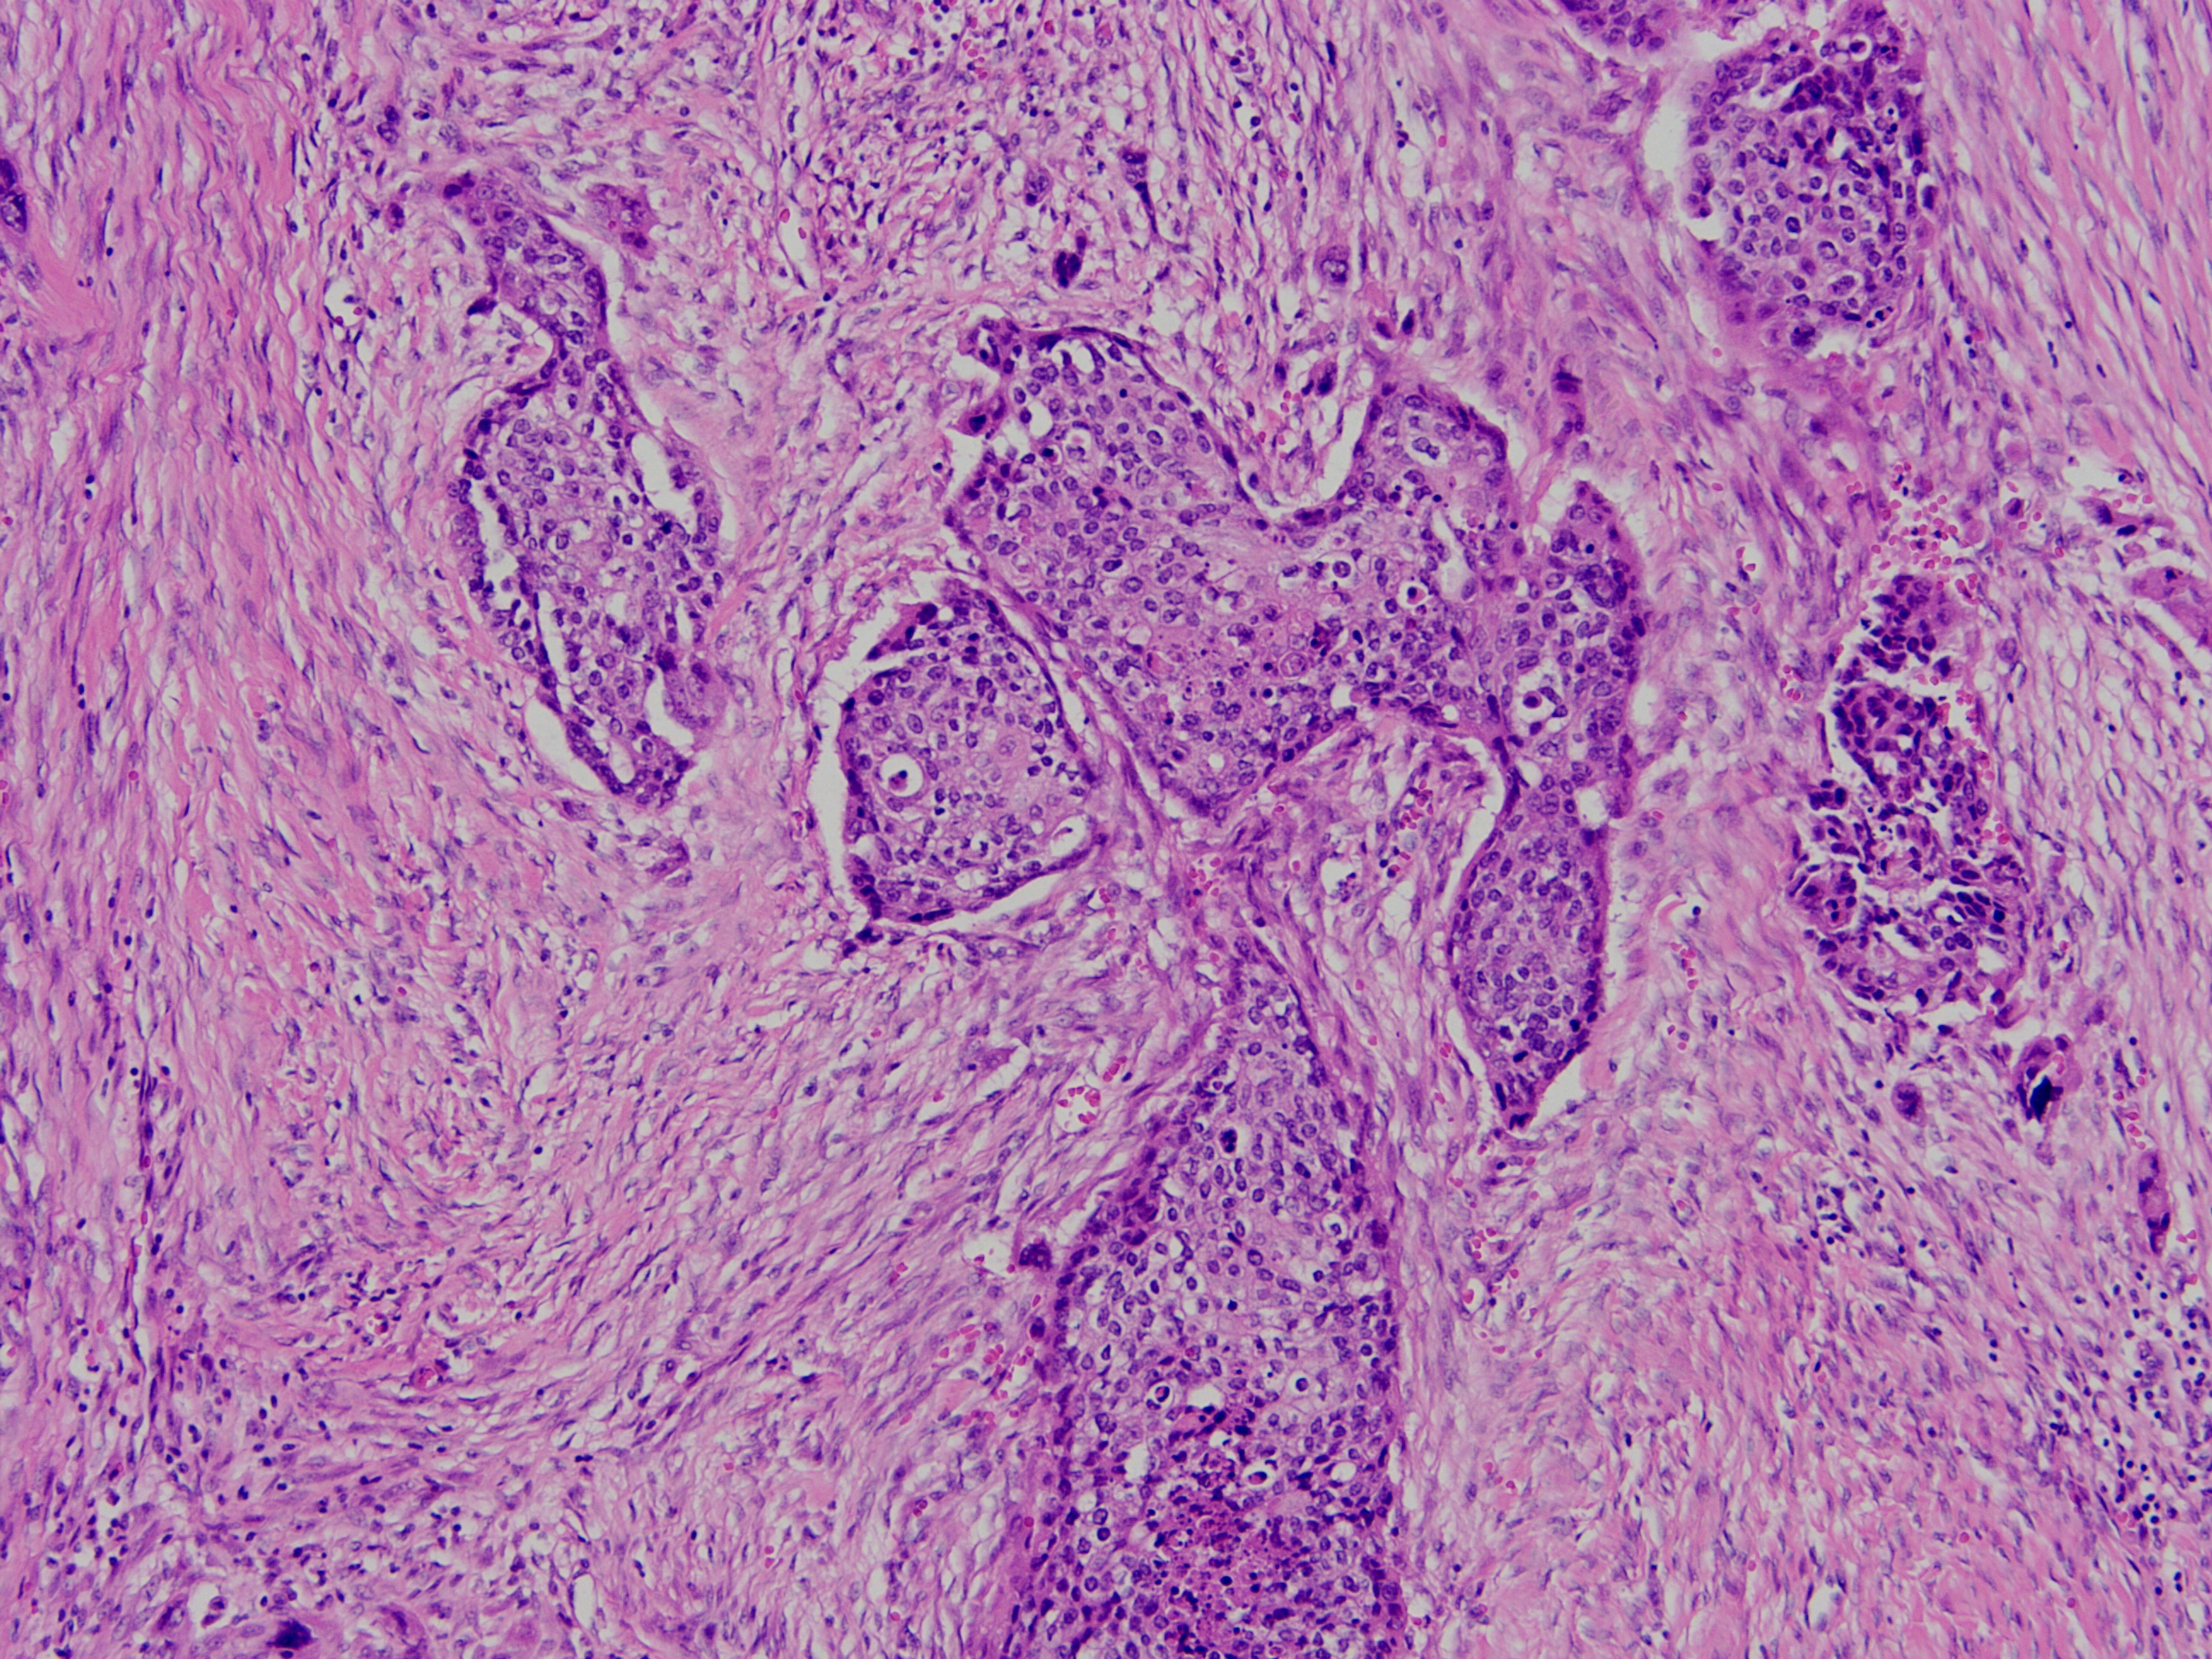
View 1: 10x objective.
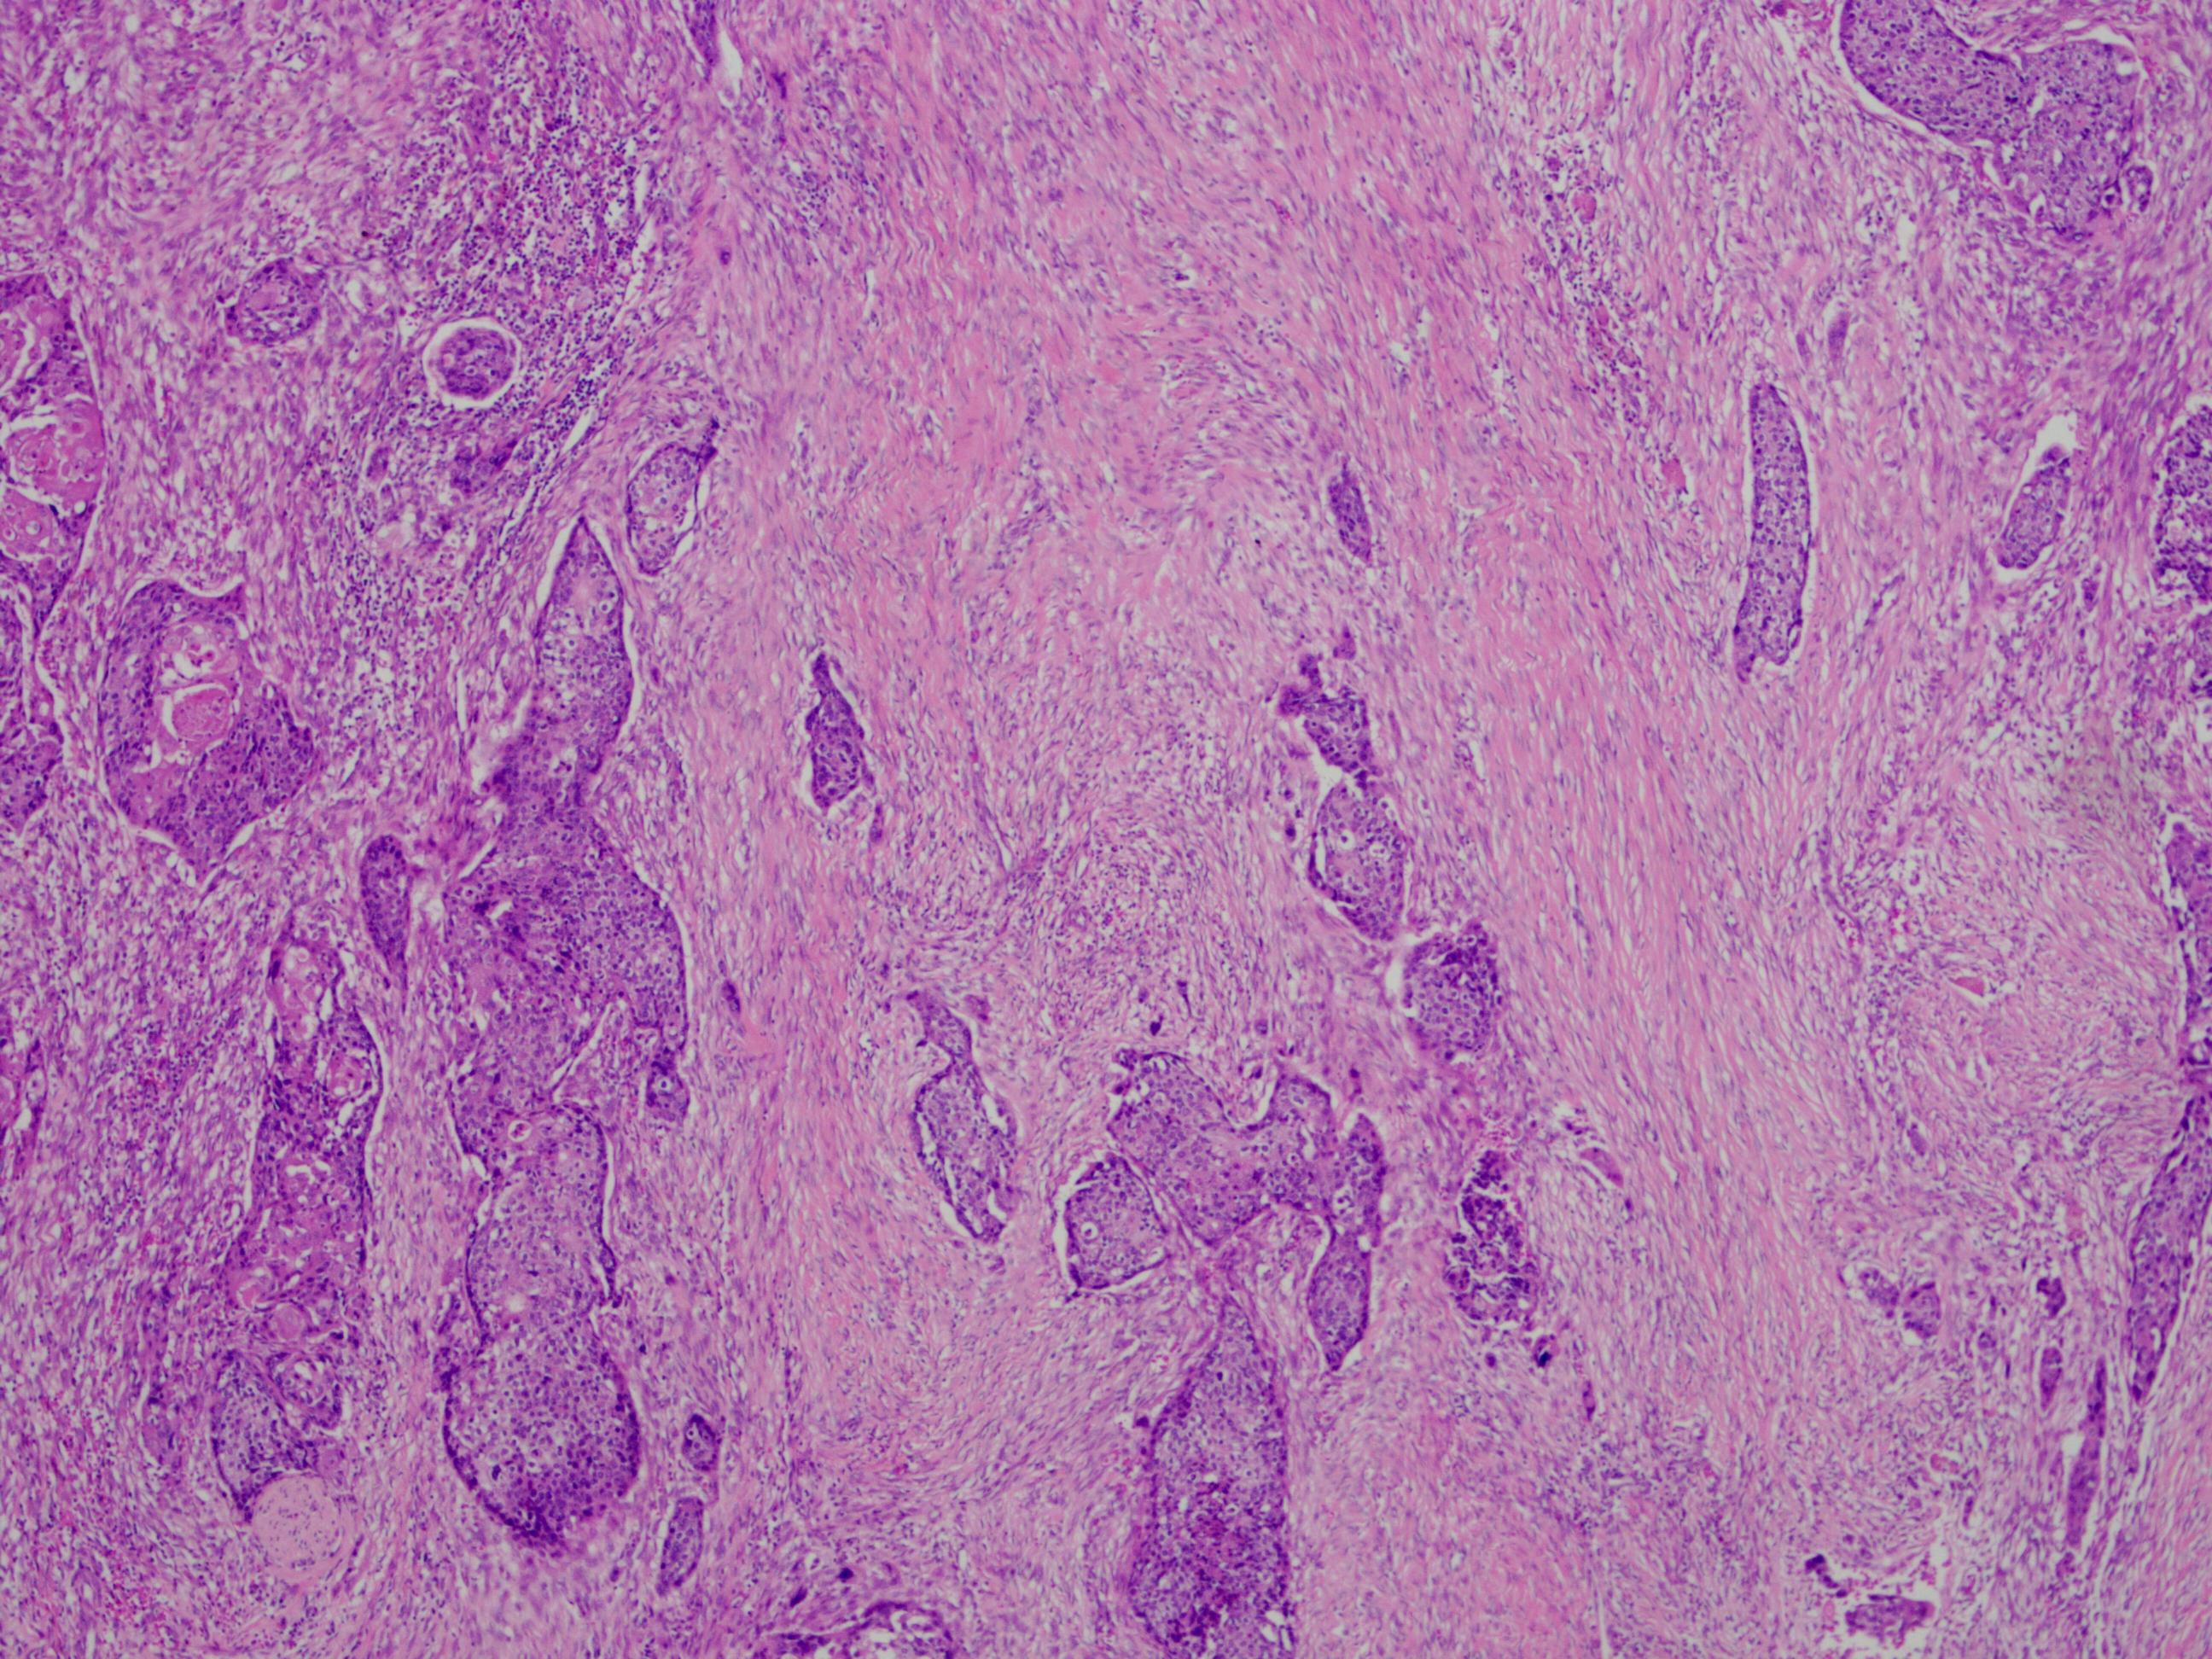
View 2: 4x objective.
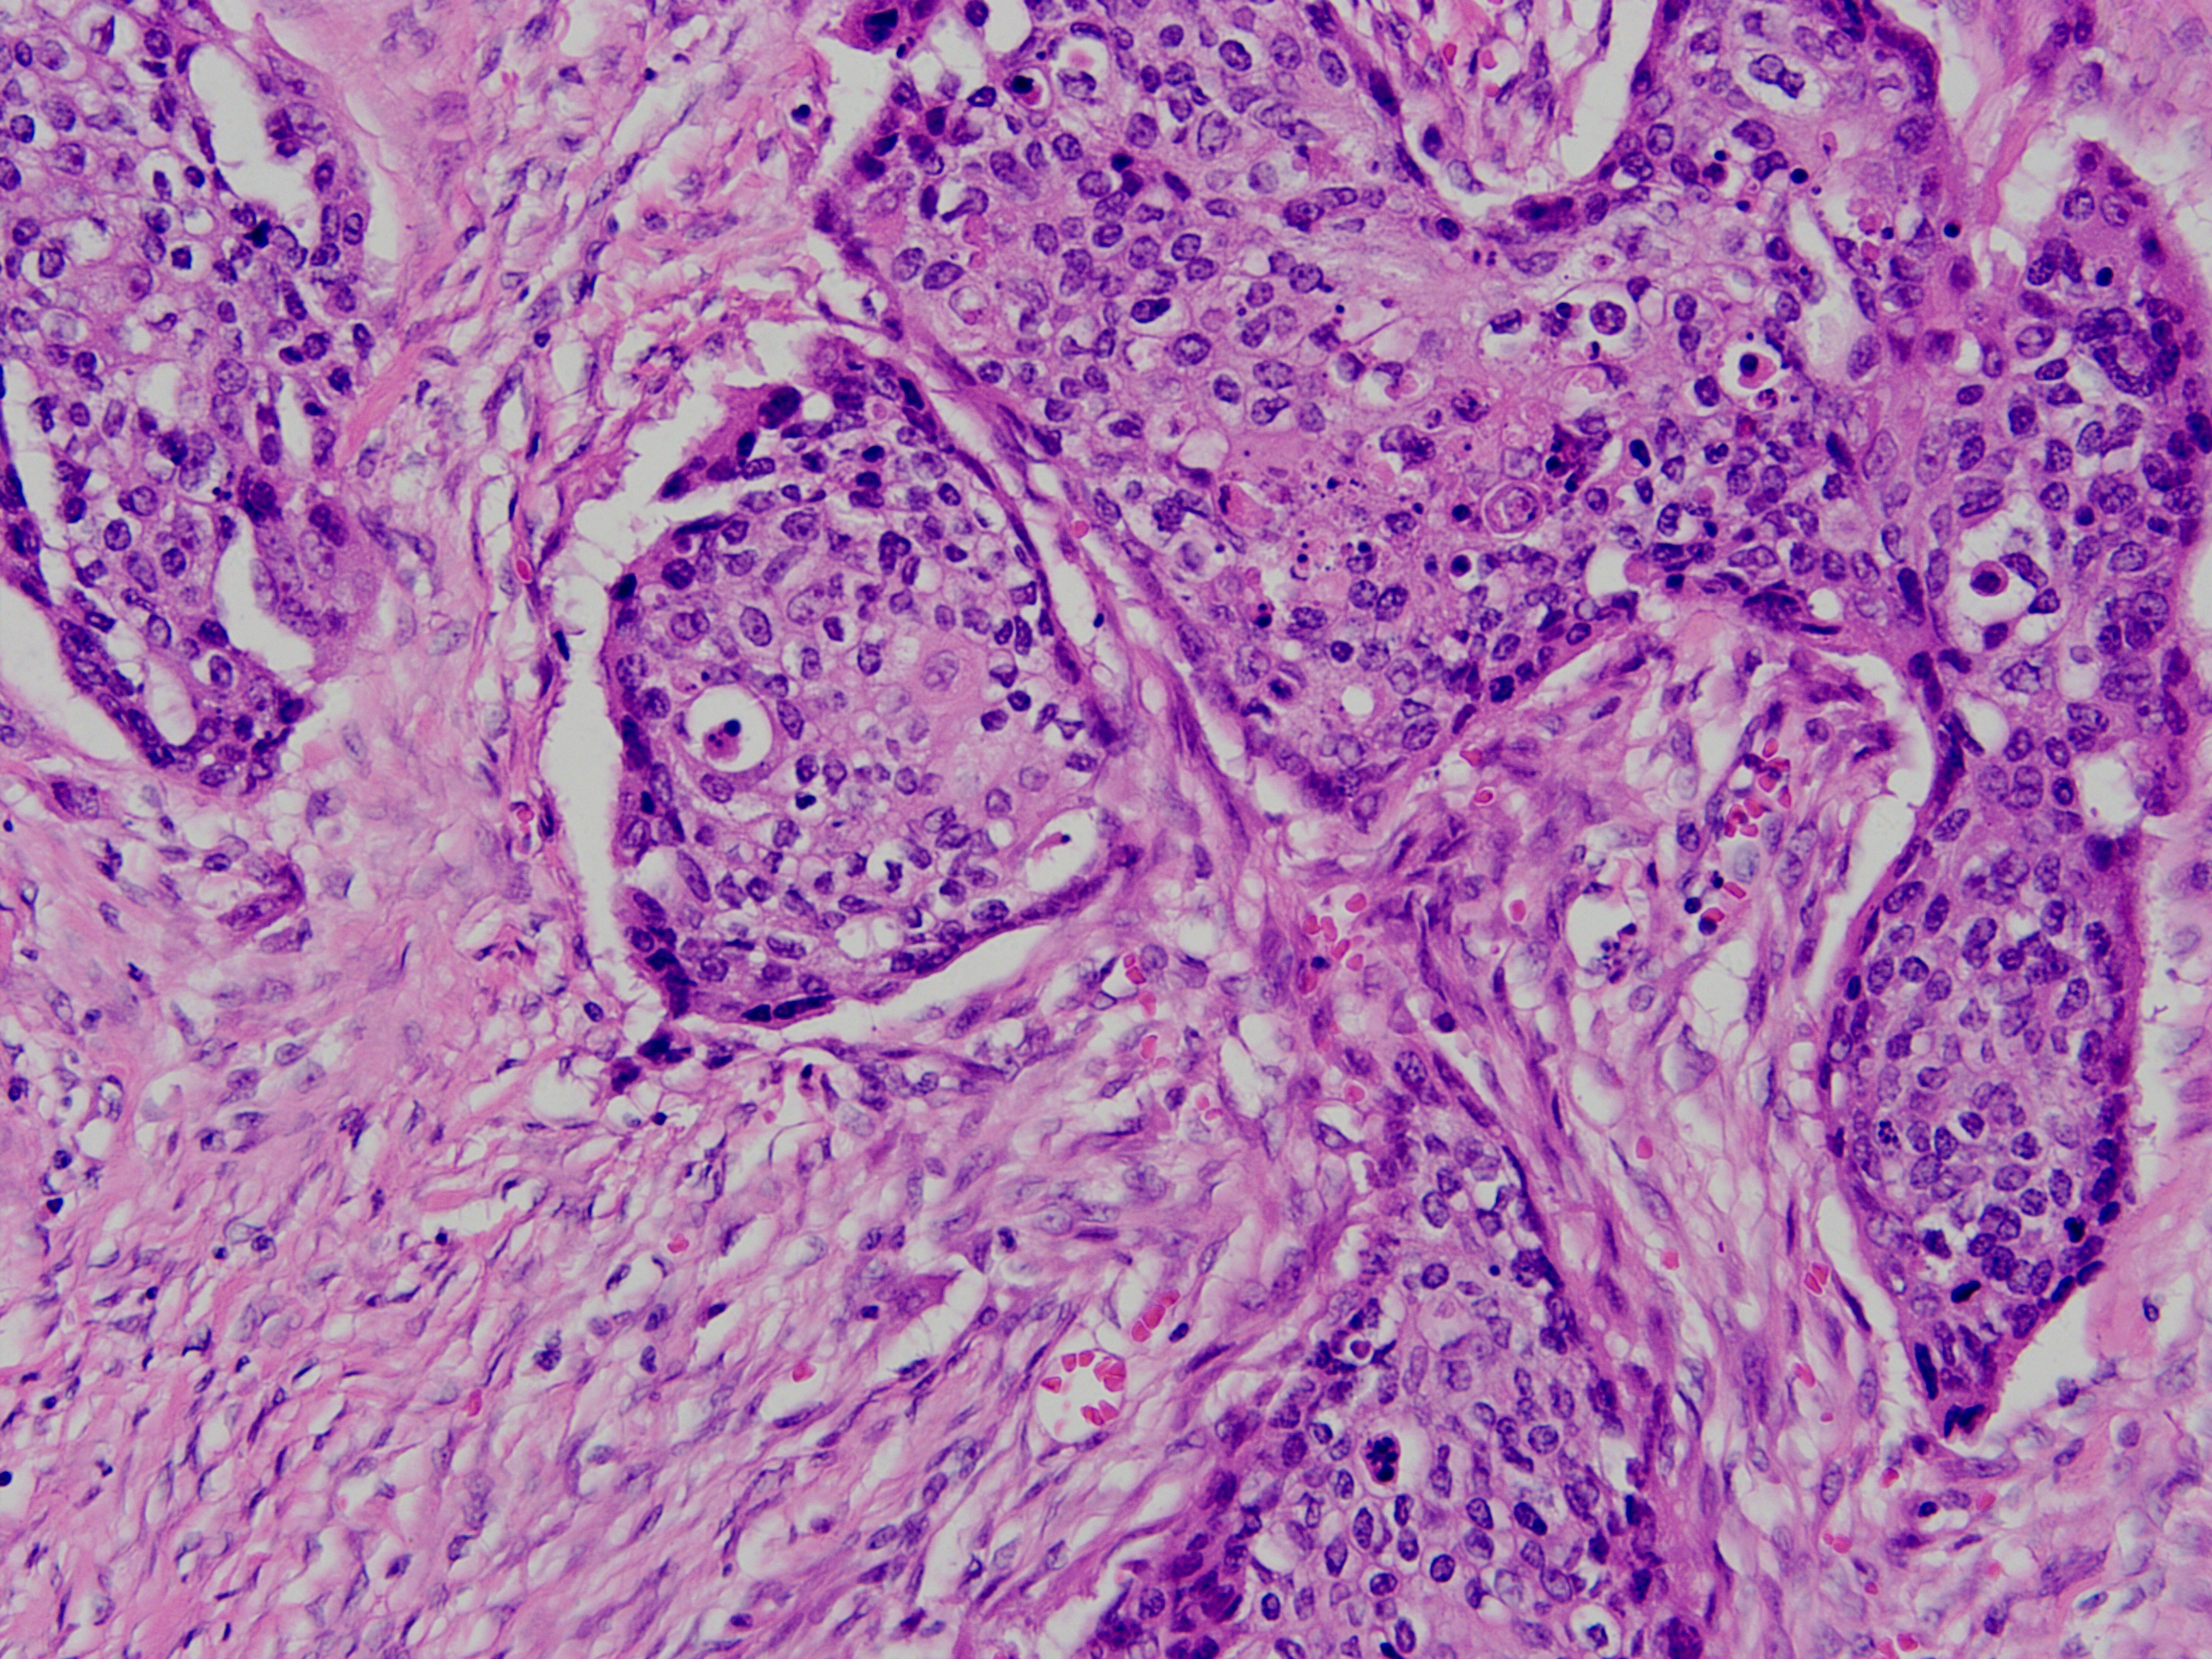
View 3: 20x objective.
Formalin-fixed, paraffin-embedded tissue from the tongue, stained with H&E; three views of one area from the core of the tumor.
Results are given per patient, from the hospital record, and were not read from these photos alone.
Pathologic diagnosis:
Squamous cell carcinoma, moderately differentiated.
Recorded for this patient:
The record does not list vascular invasion, perineural invasion or lymph node metastasis. The resection margin was recorded as clear of tumor.